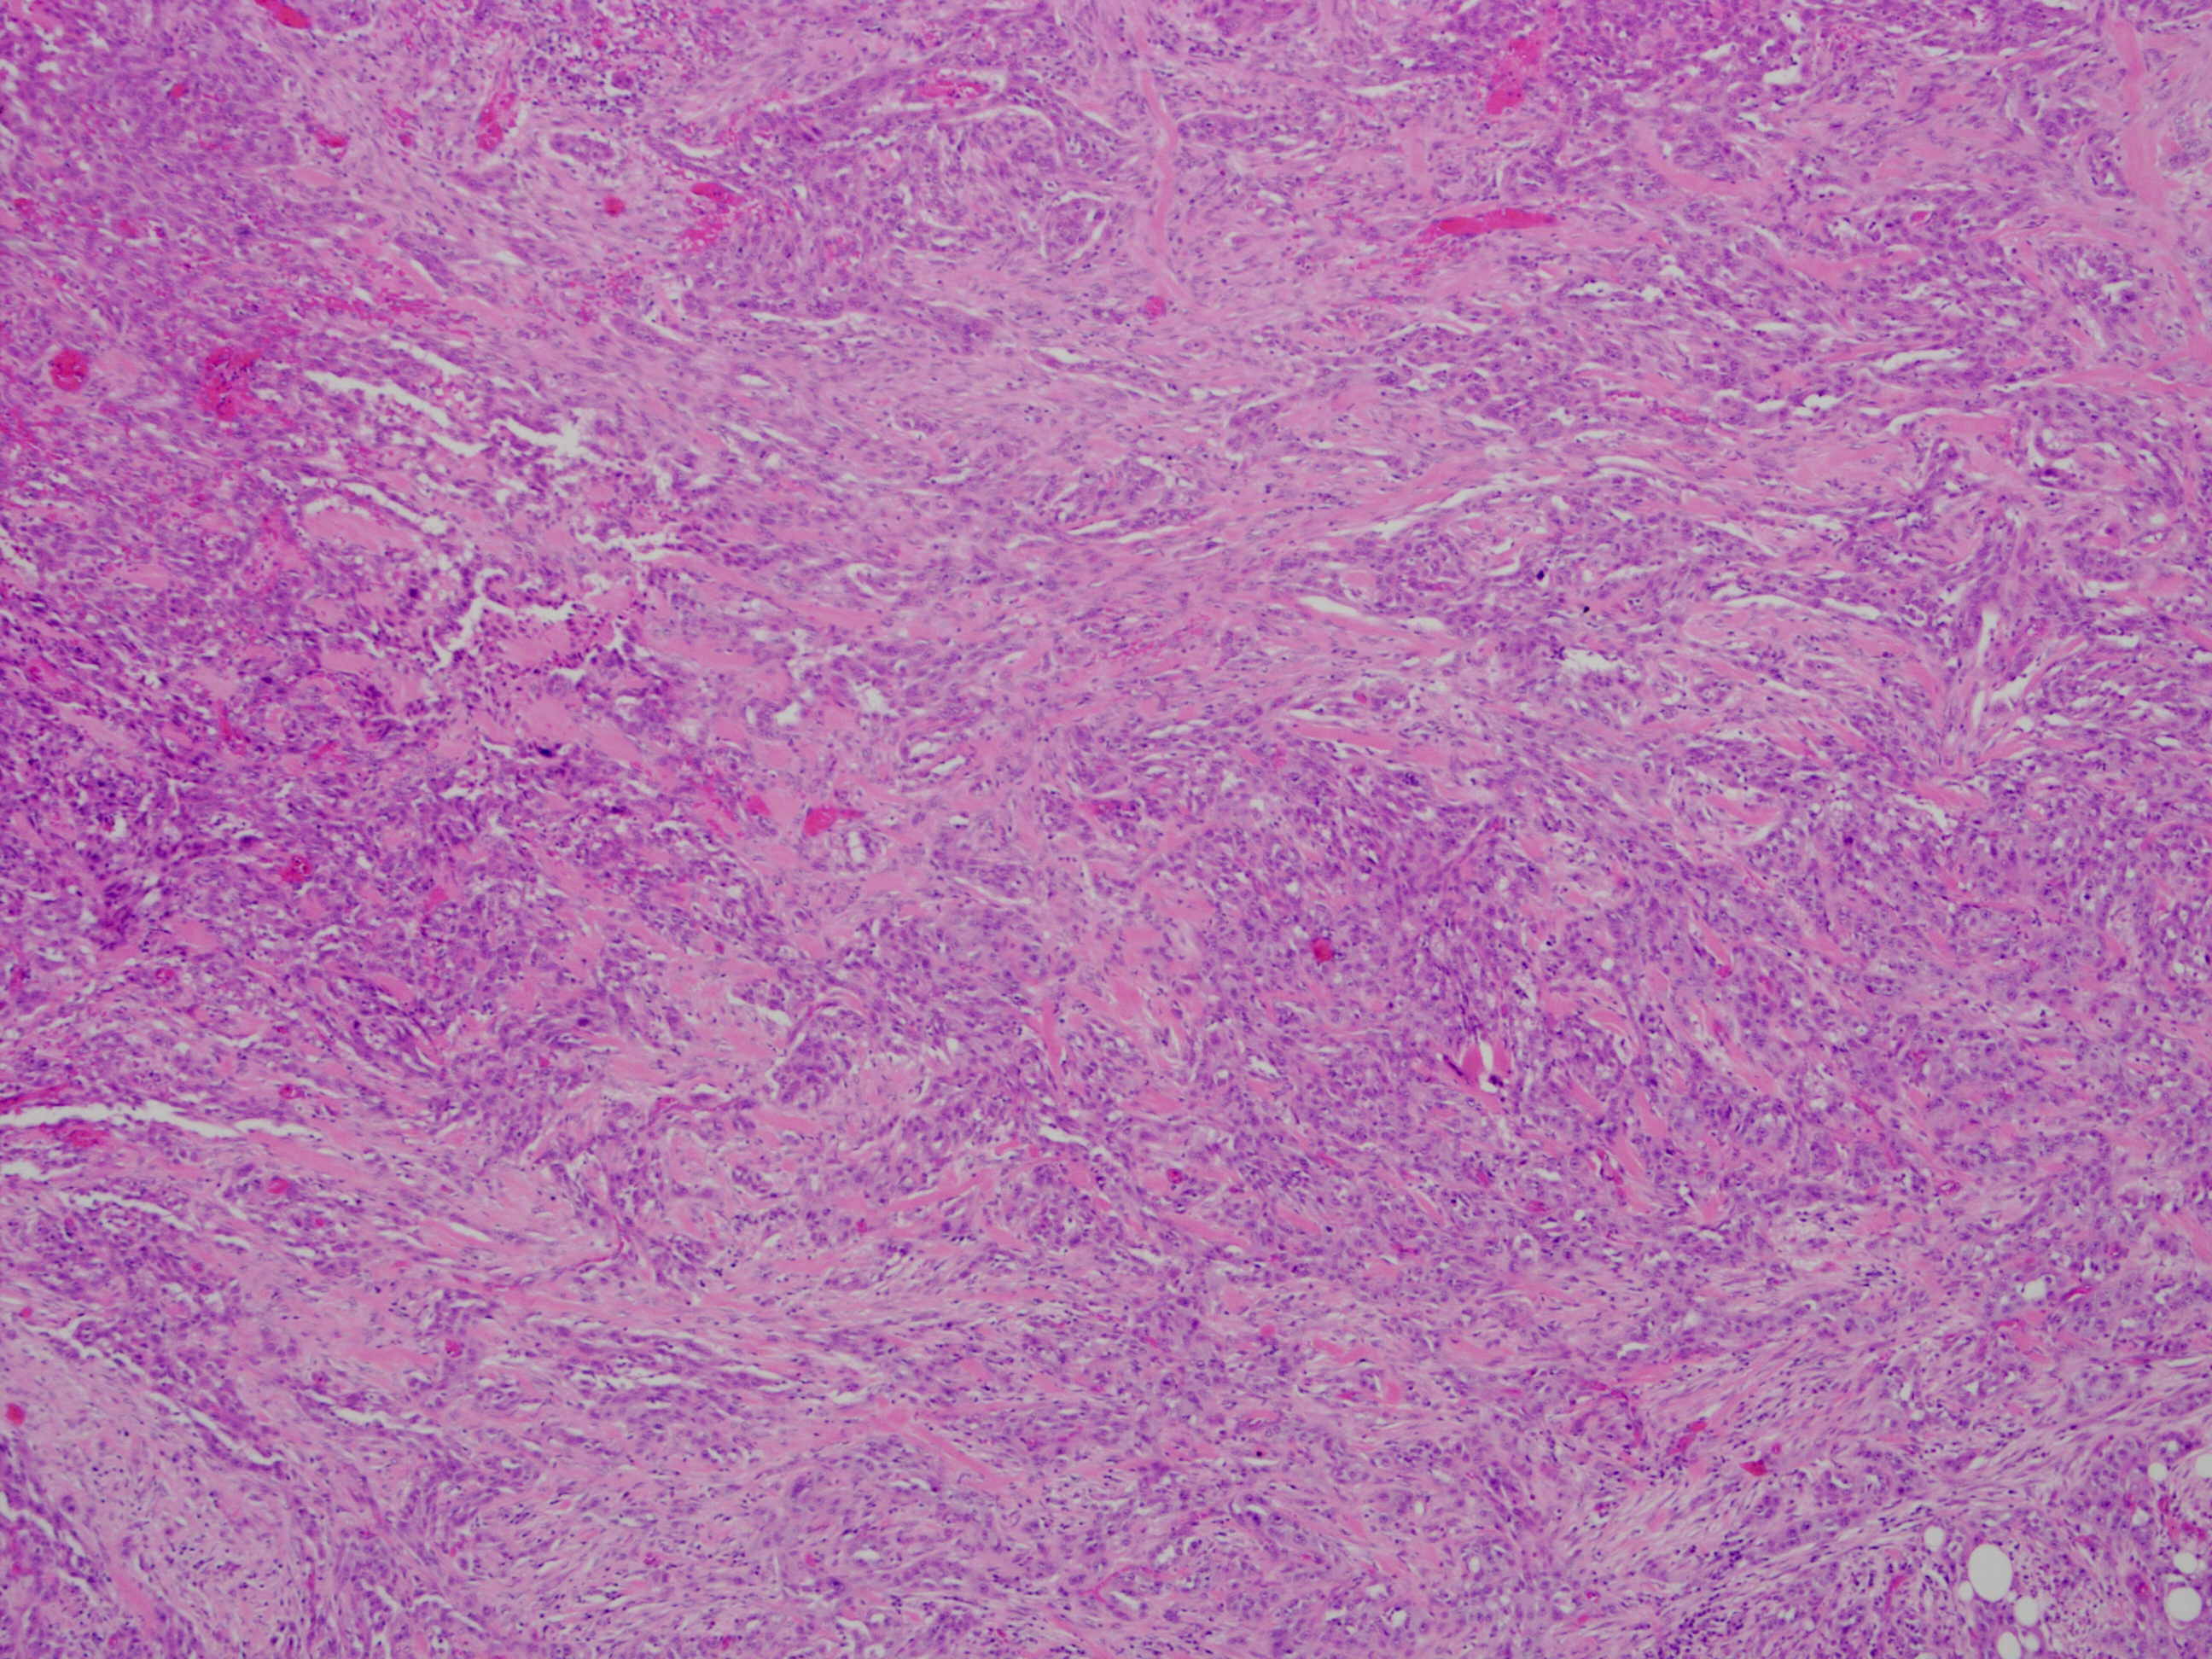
Above: ×40.
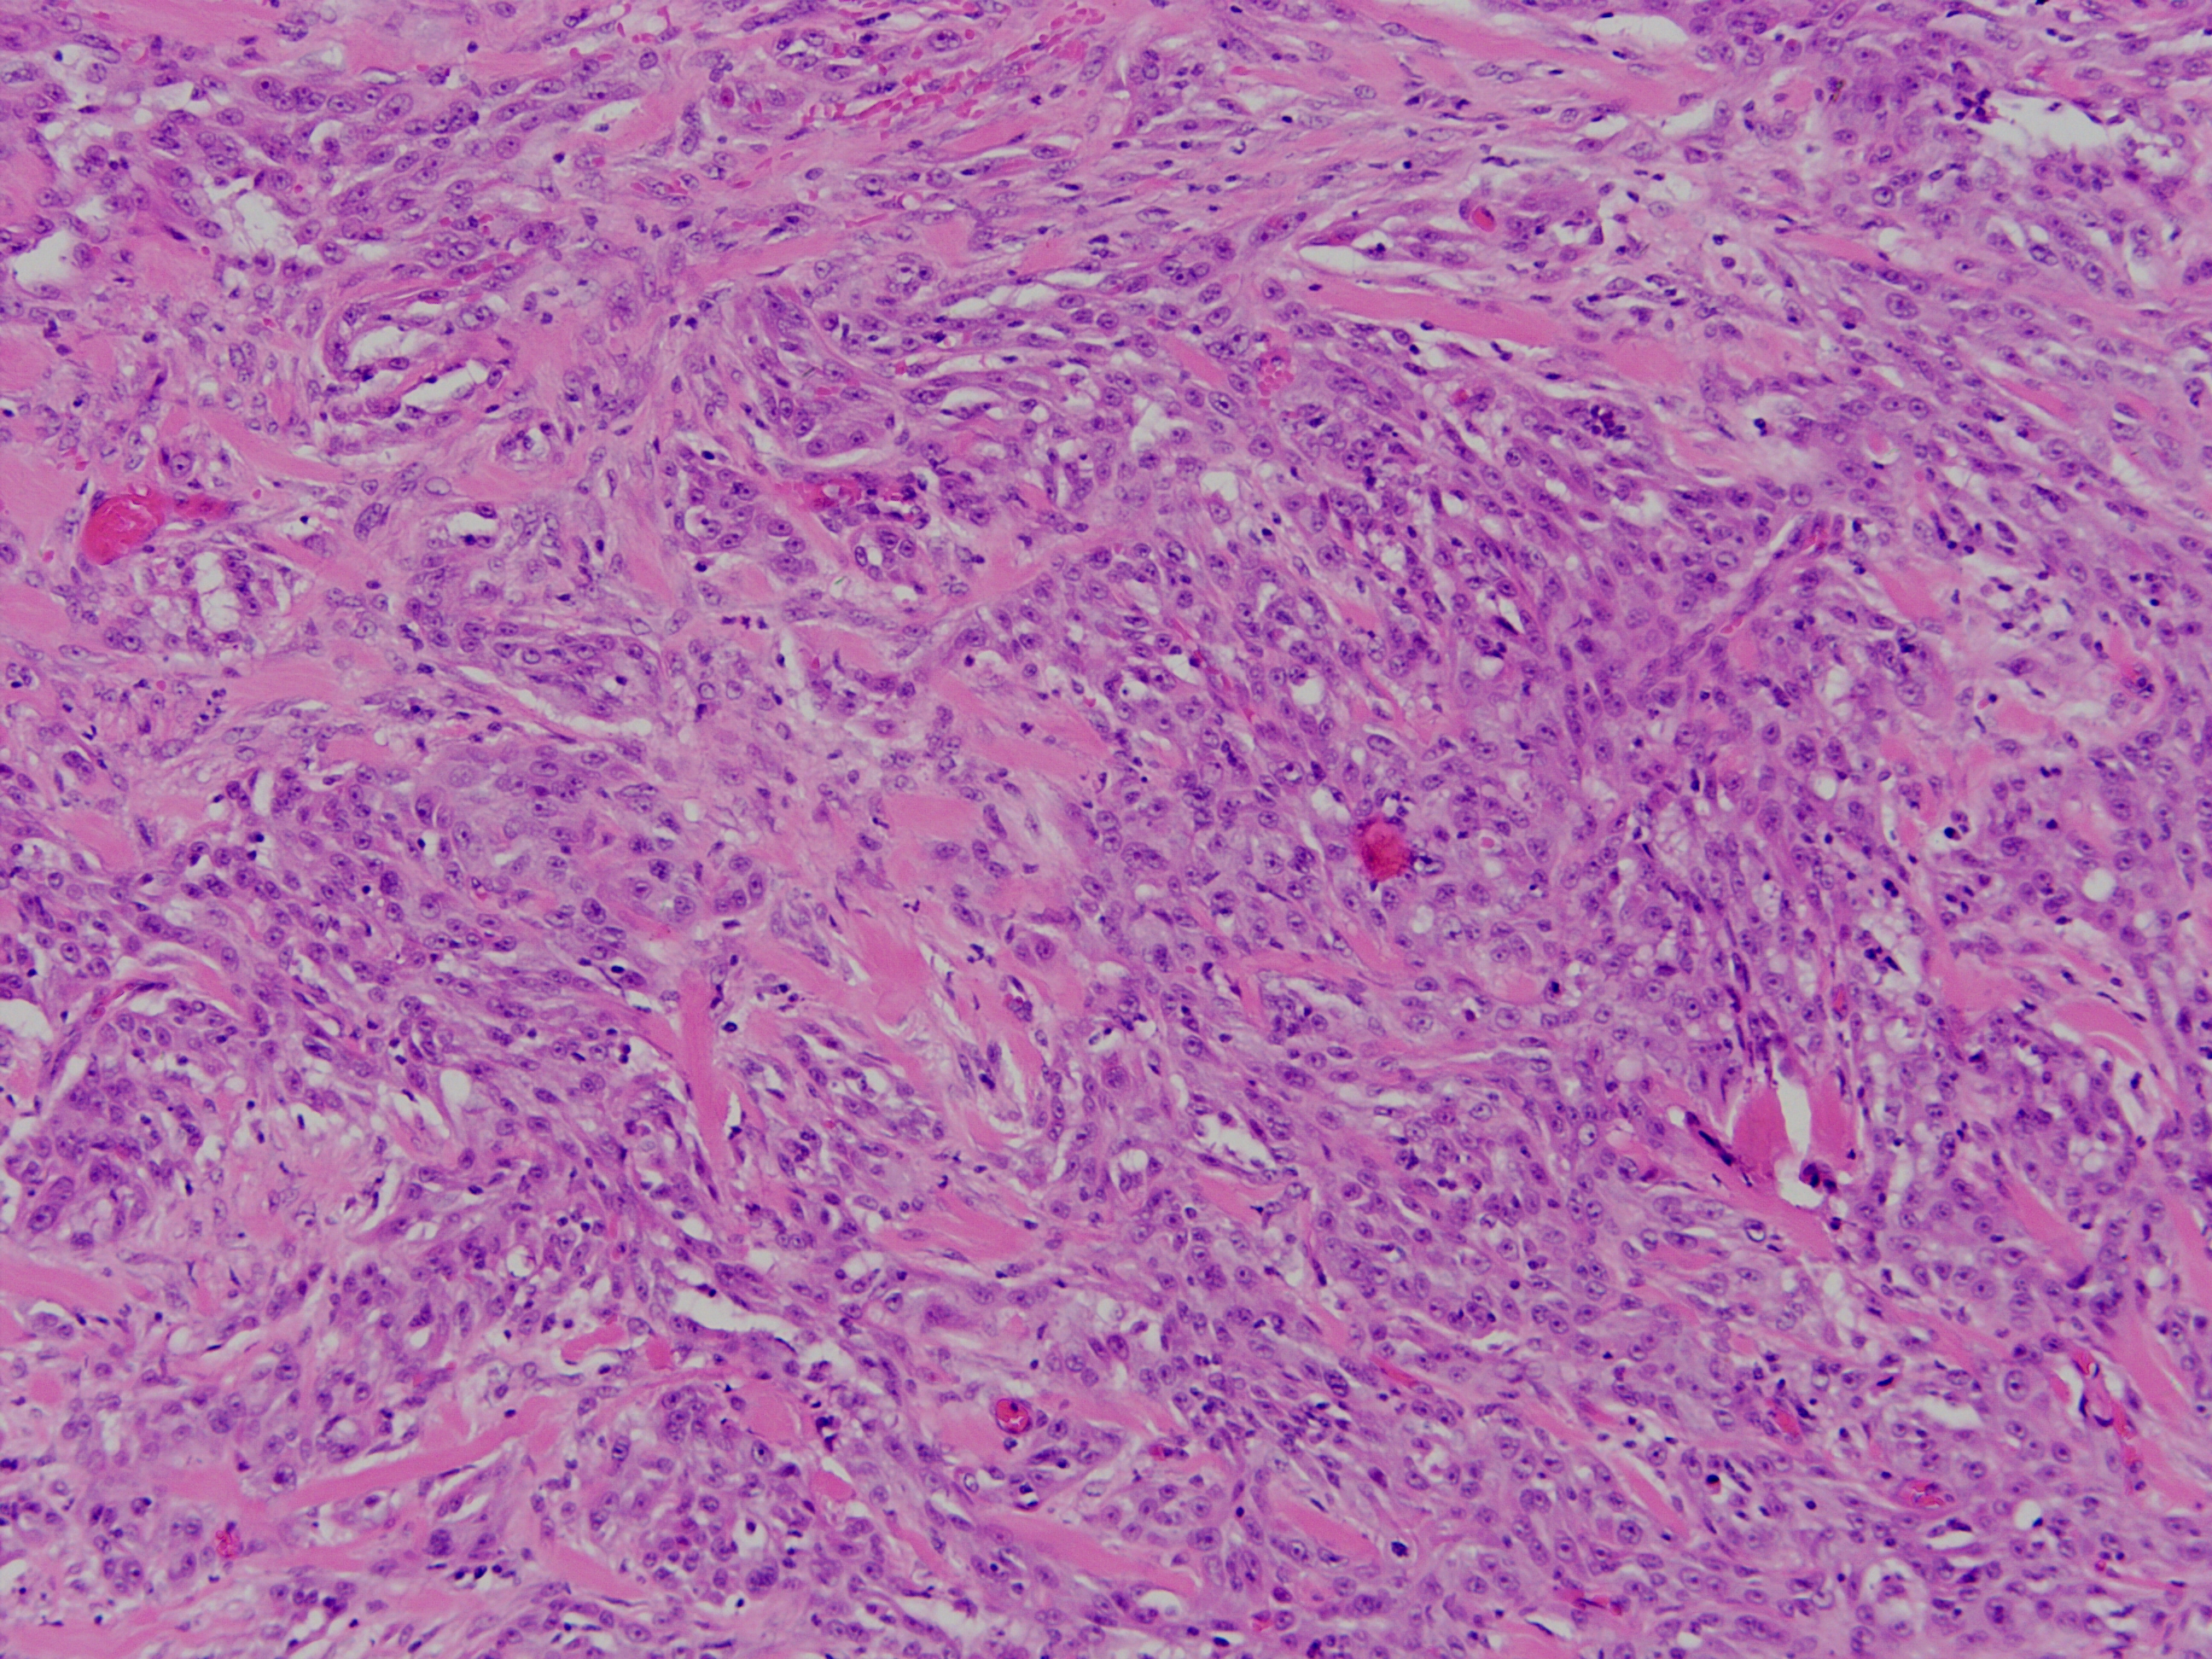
Above: ×100.
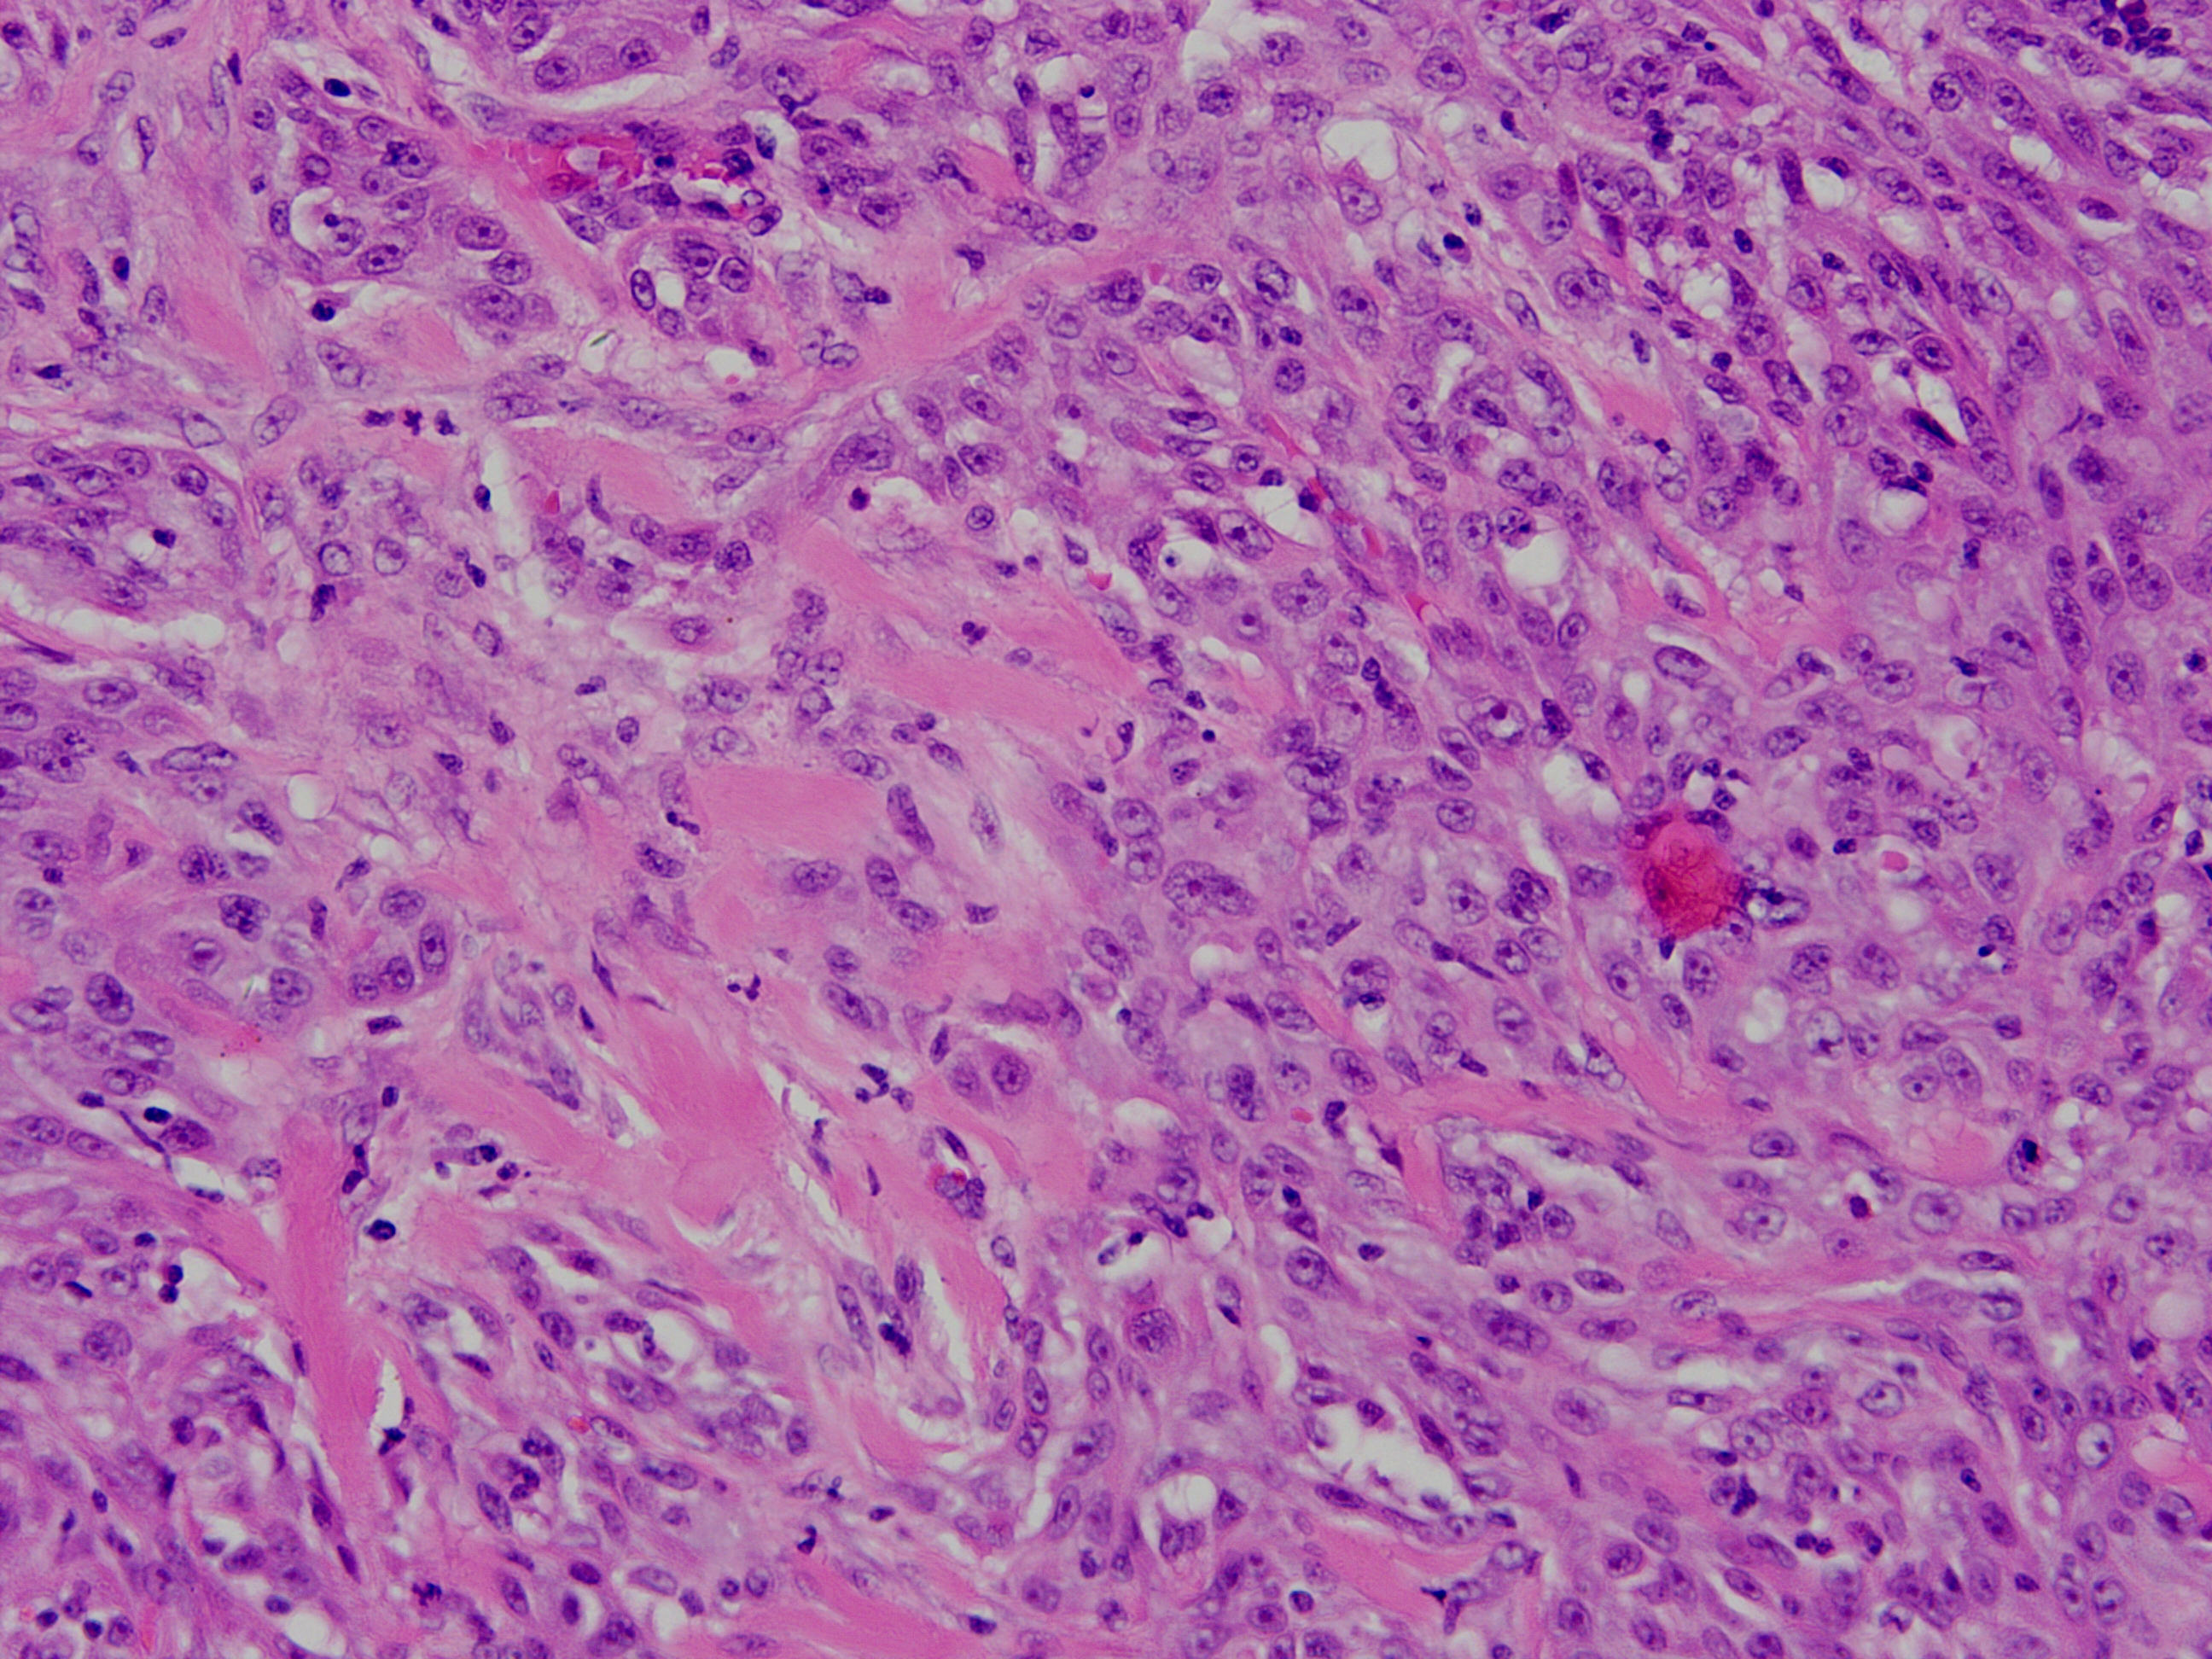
Above: ×200.
Three views of one area: a lesion removed from the oral cavity or oropharynx, stained with H&E, showing the center of the lesion.
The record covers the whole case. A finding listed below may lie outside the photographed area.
The recorded diagnosis is squamous cell carcinoma, moderately differentiated. The patient's record lists lymph node metastasis. No evidence of vascular invasion or perineural invasion is recorded. The record gives the resection margin as negative.